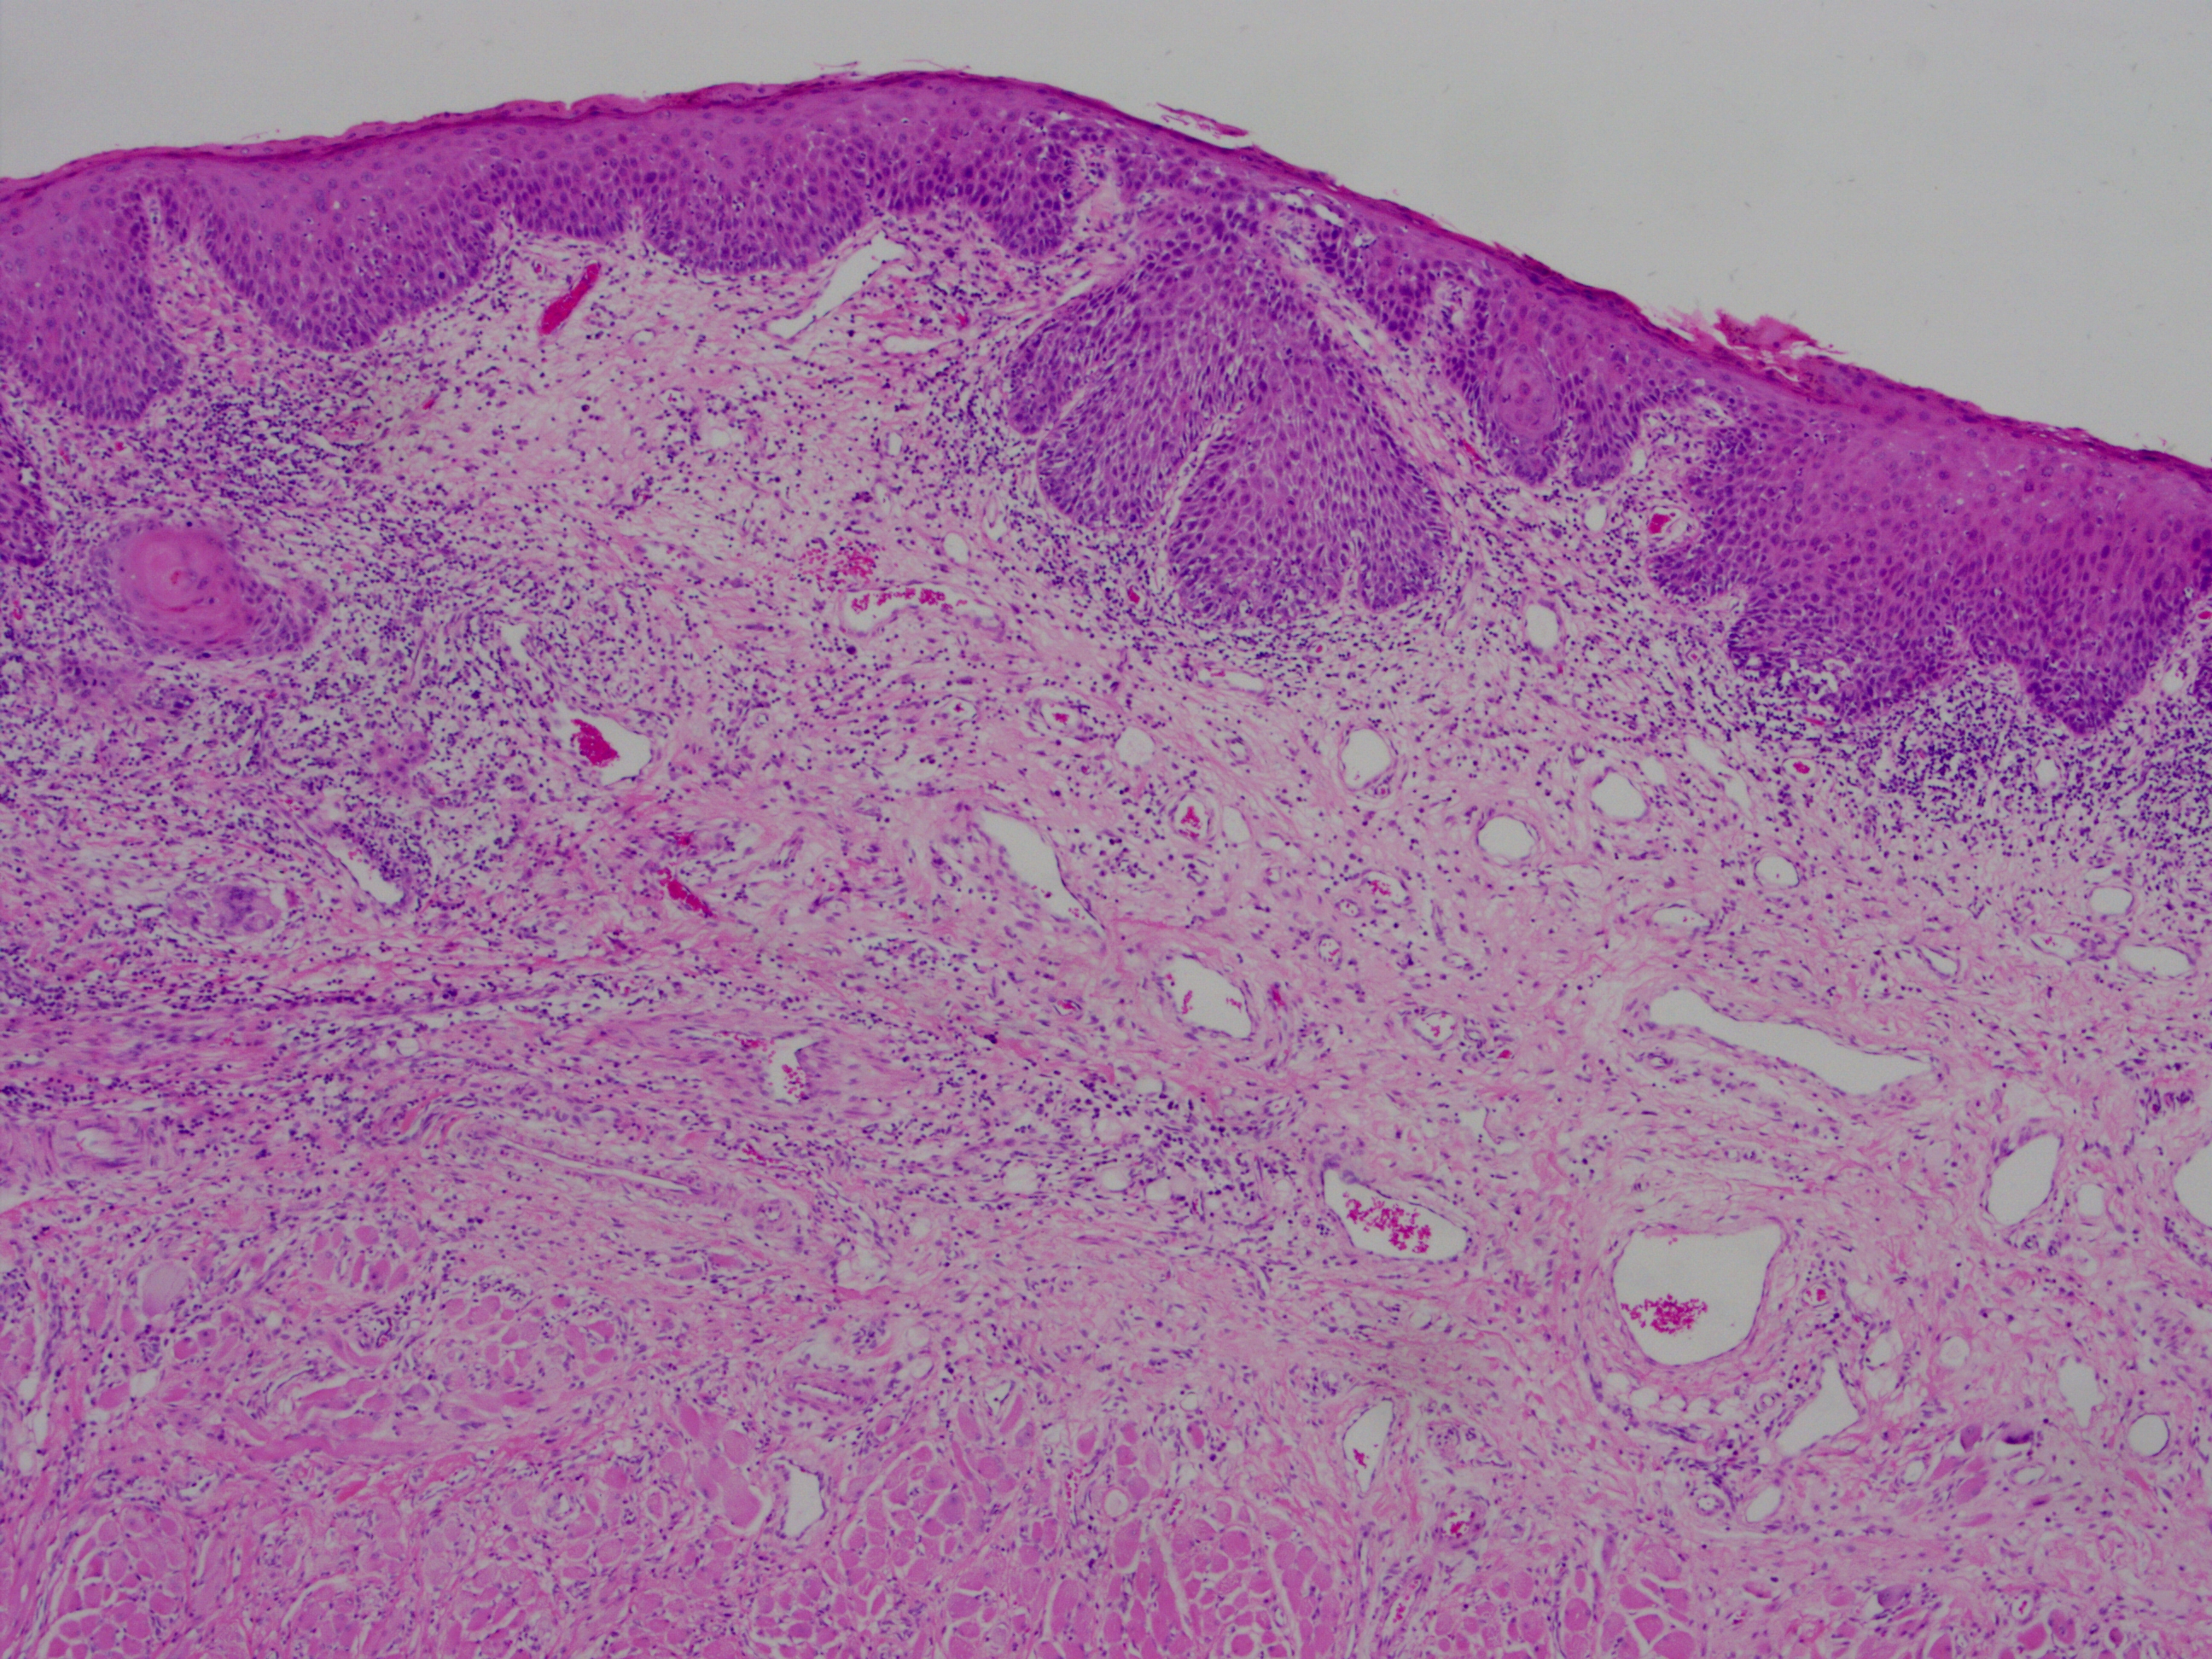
Figure 1. H&E, 4x objective.
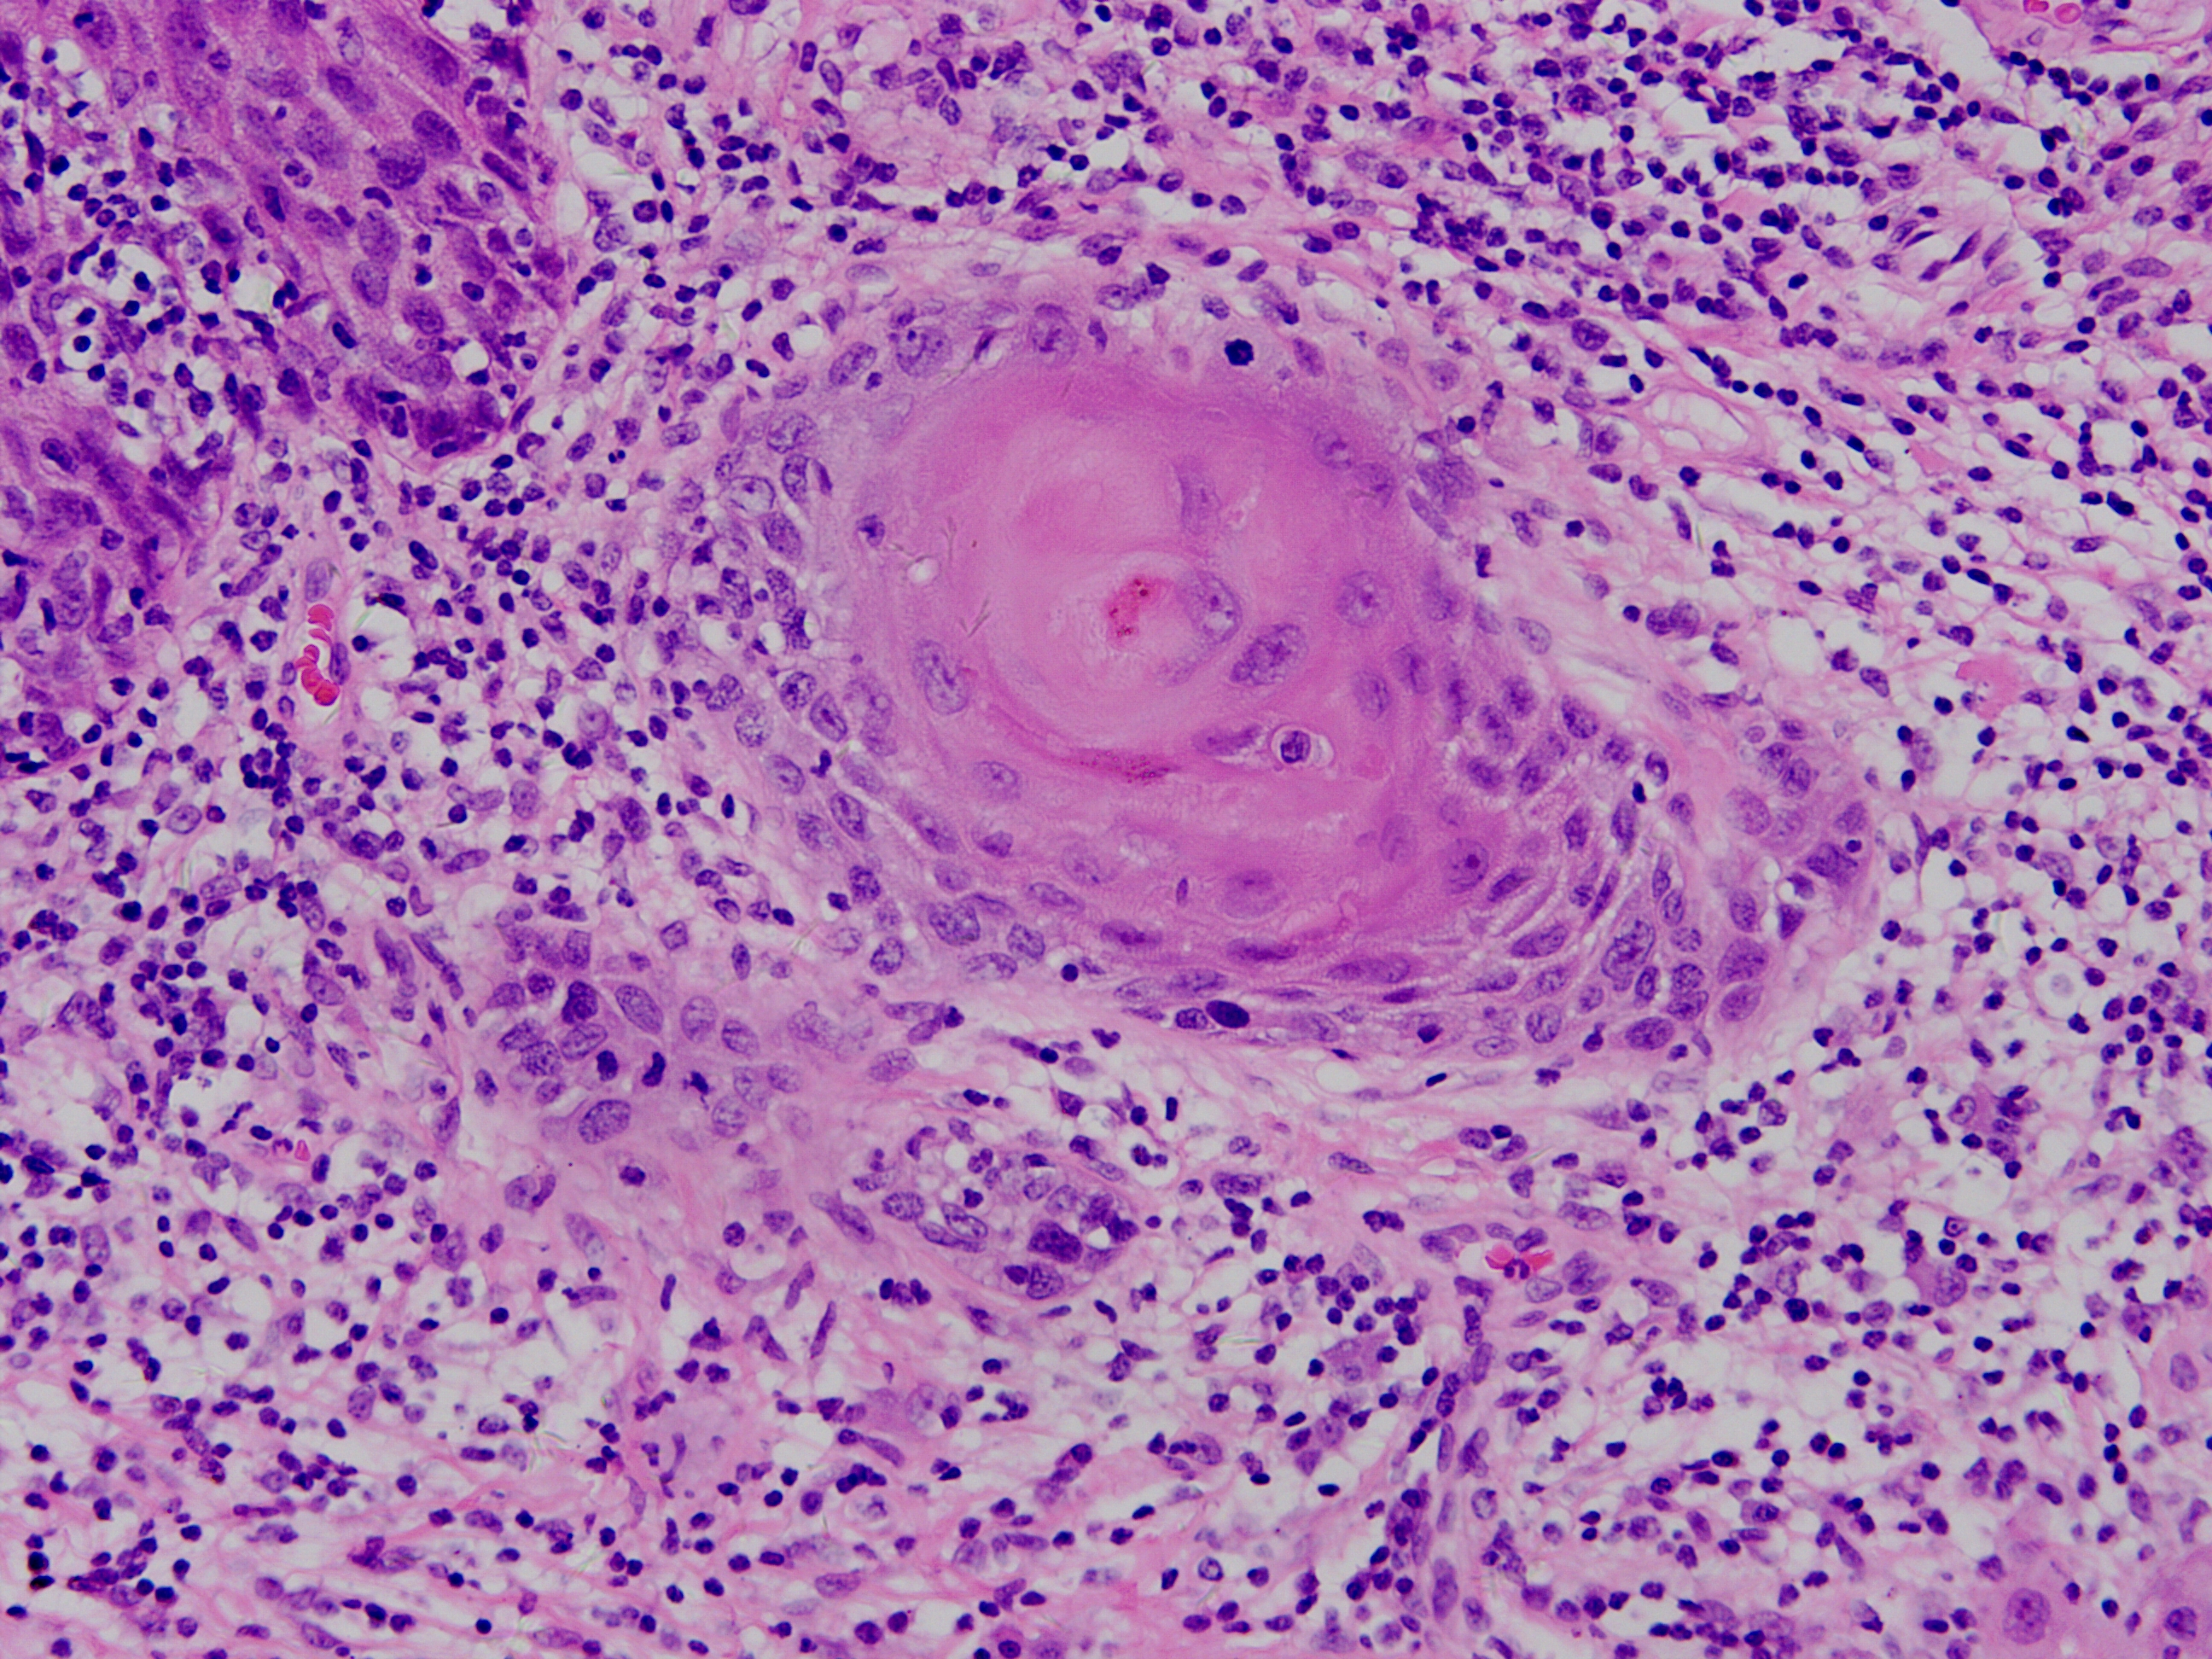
Figure 2. H&E, 20x objective.
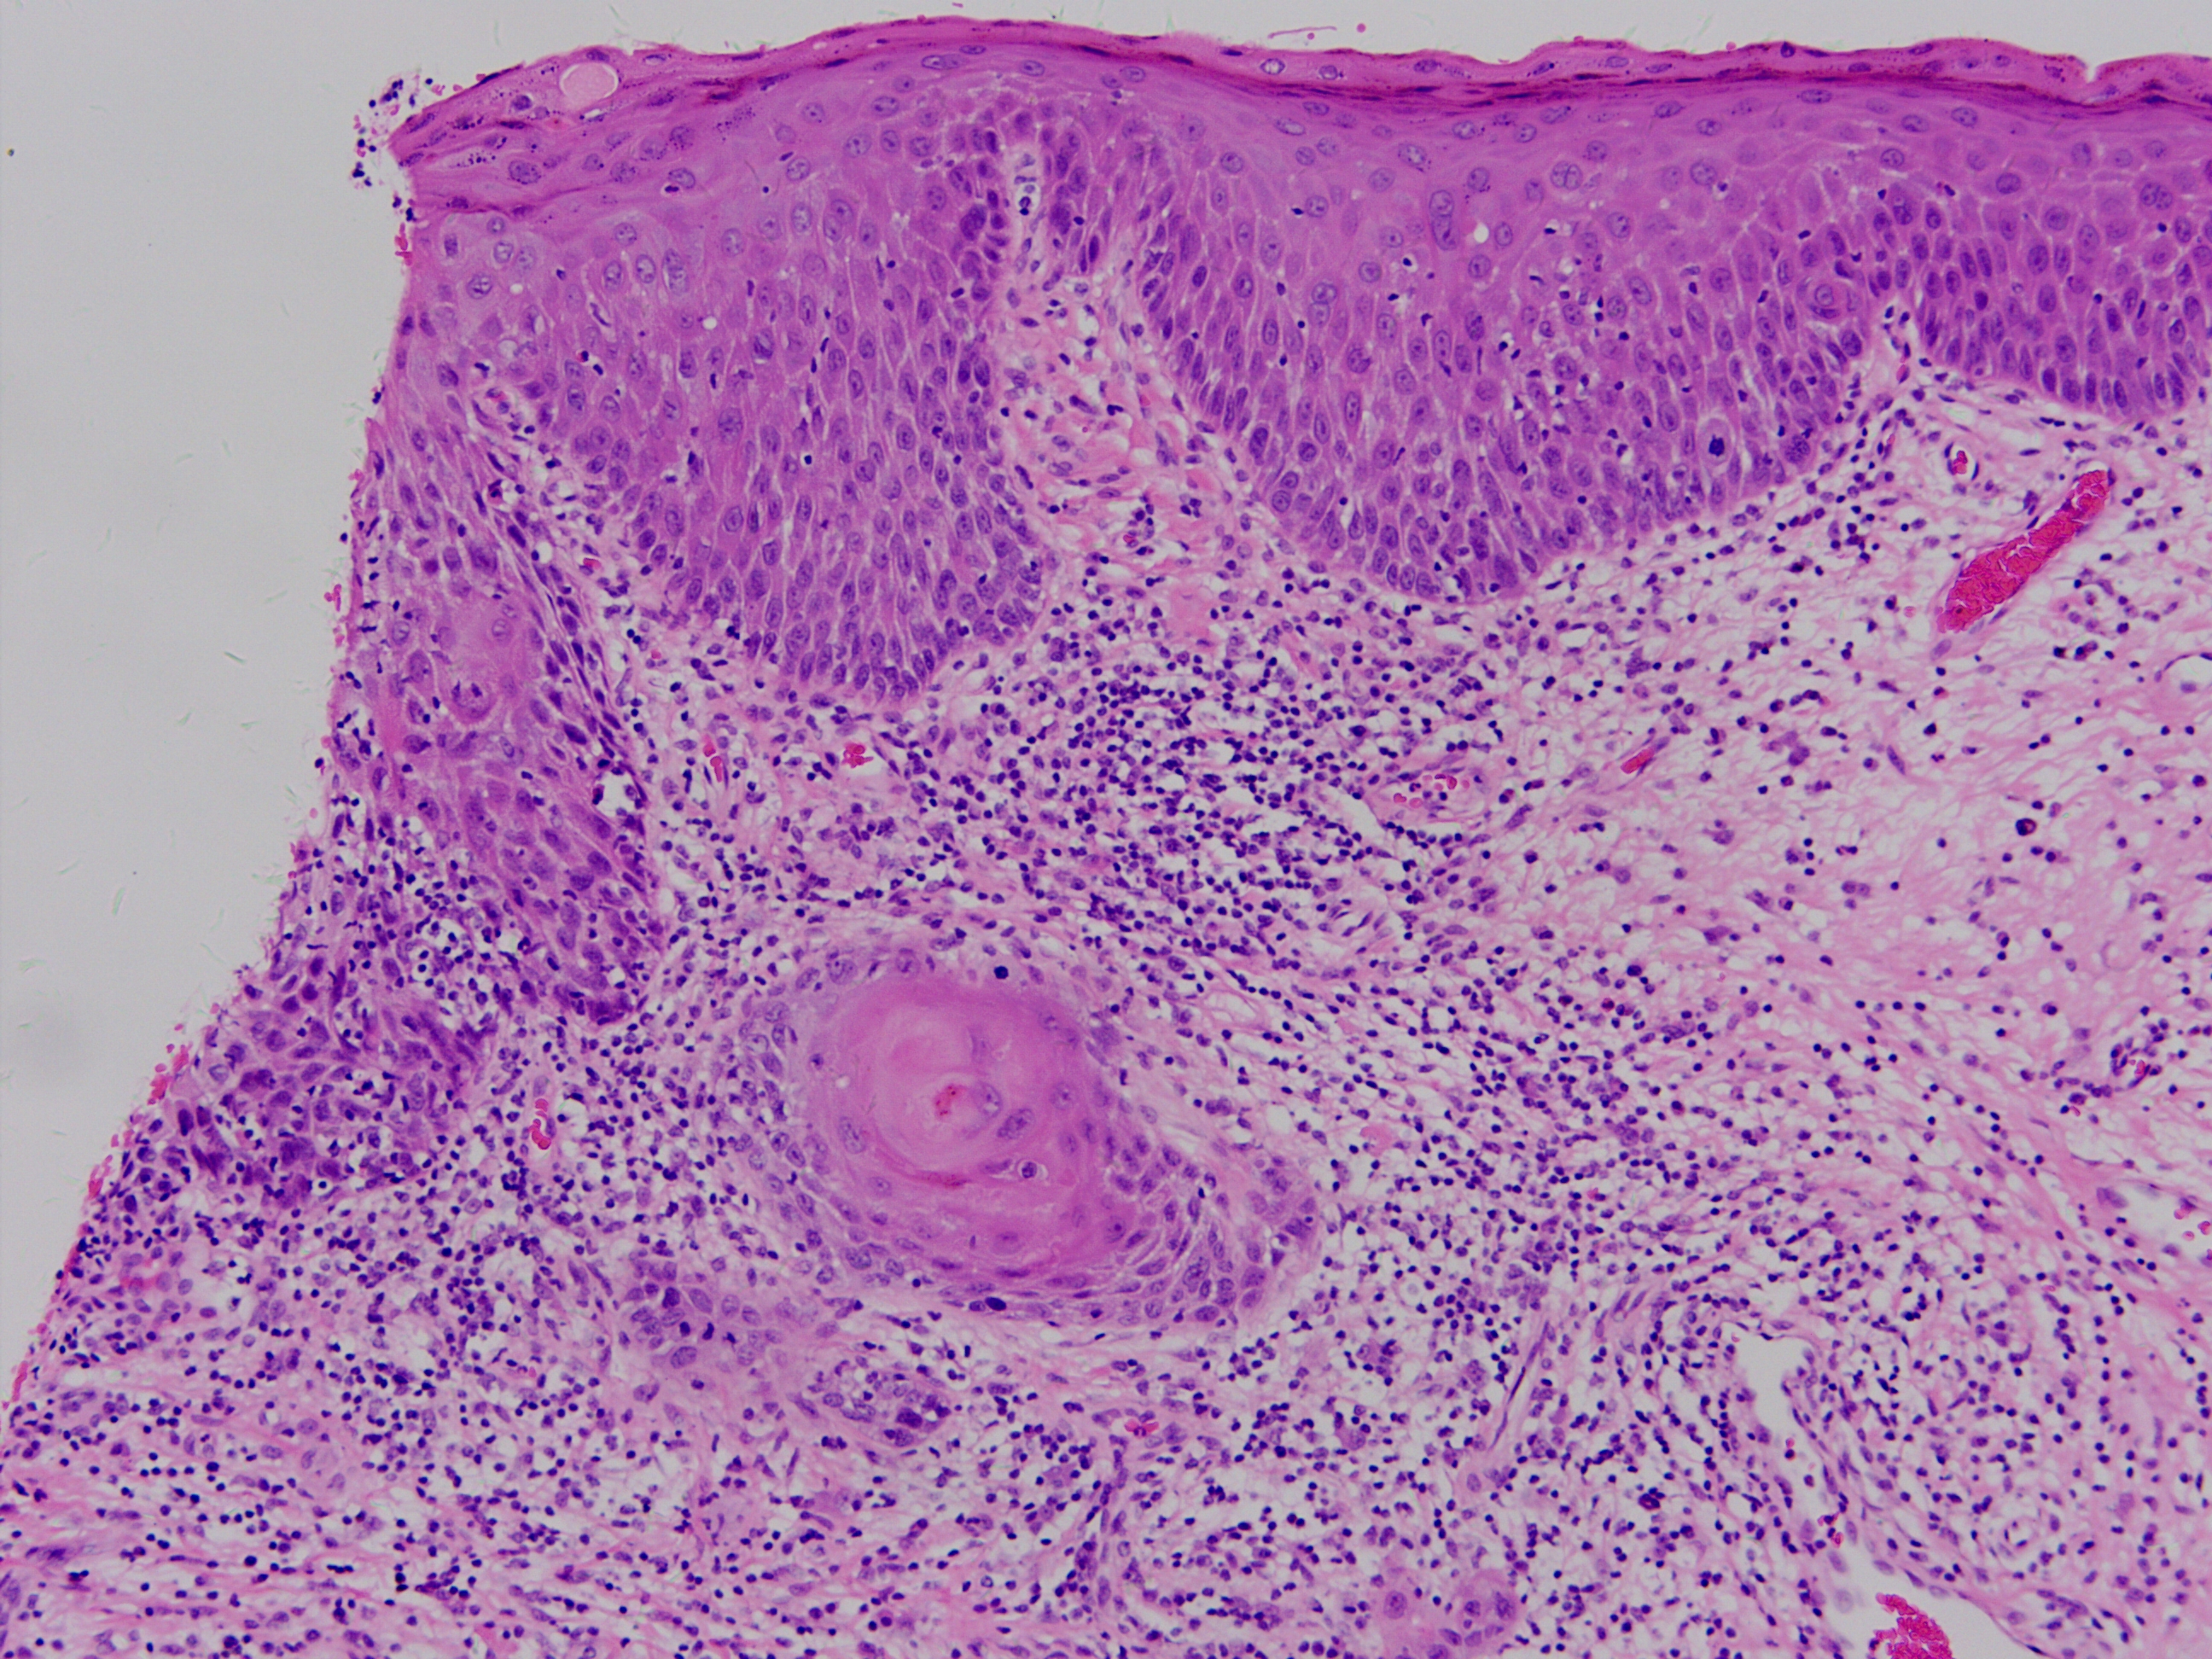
Figure 3. H&E, 10x objective.
Three views of one area: a lesion removed from the tongue, stained with H&E, showing the lesion.
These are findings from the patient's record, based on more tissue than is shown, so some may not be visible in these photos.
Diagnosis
Squamous cell carcinoma (SCC), well differentiated.
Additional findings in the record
The record shows no perineural invasion, vascular invasion or metastasis to head and neck lymph nodes. The surgical margin was recorded as negative.